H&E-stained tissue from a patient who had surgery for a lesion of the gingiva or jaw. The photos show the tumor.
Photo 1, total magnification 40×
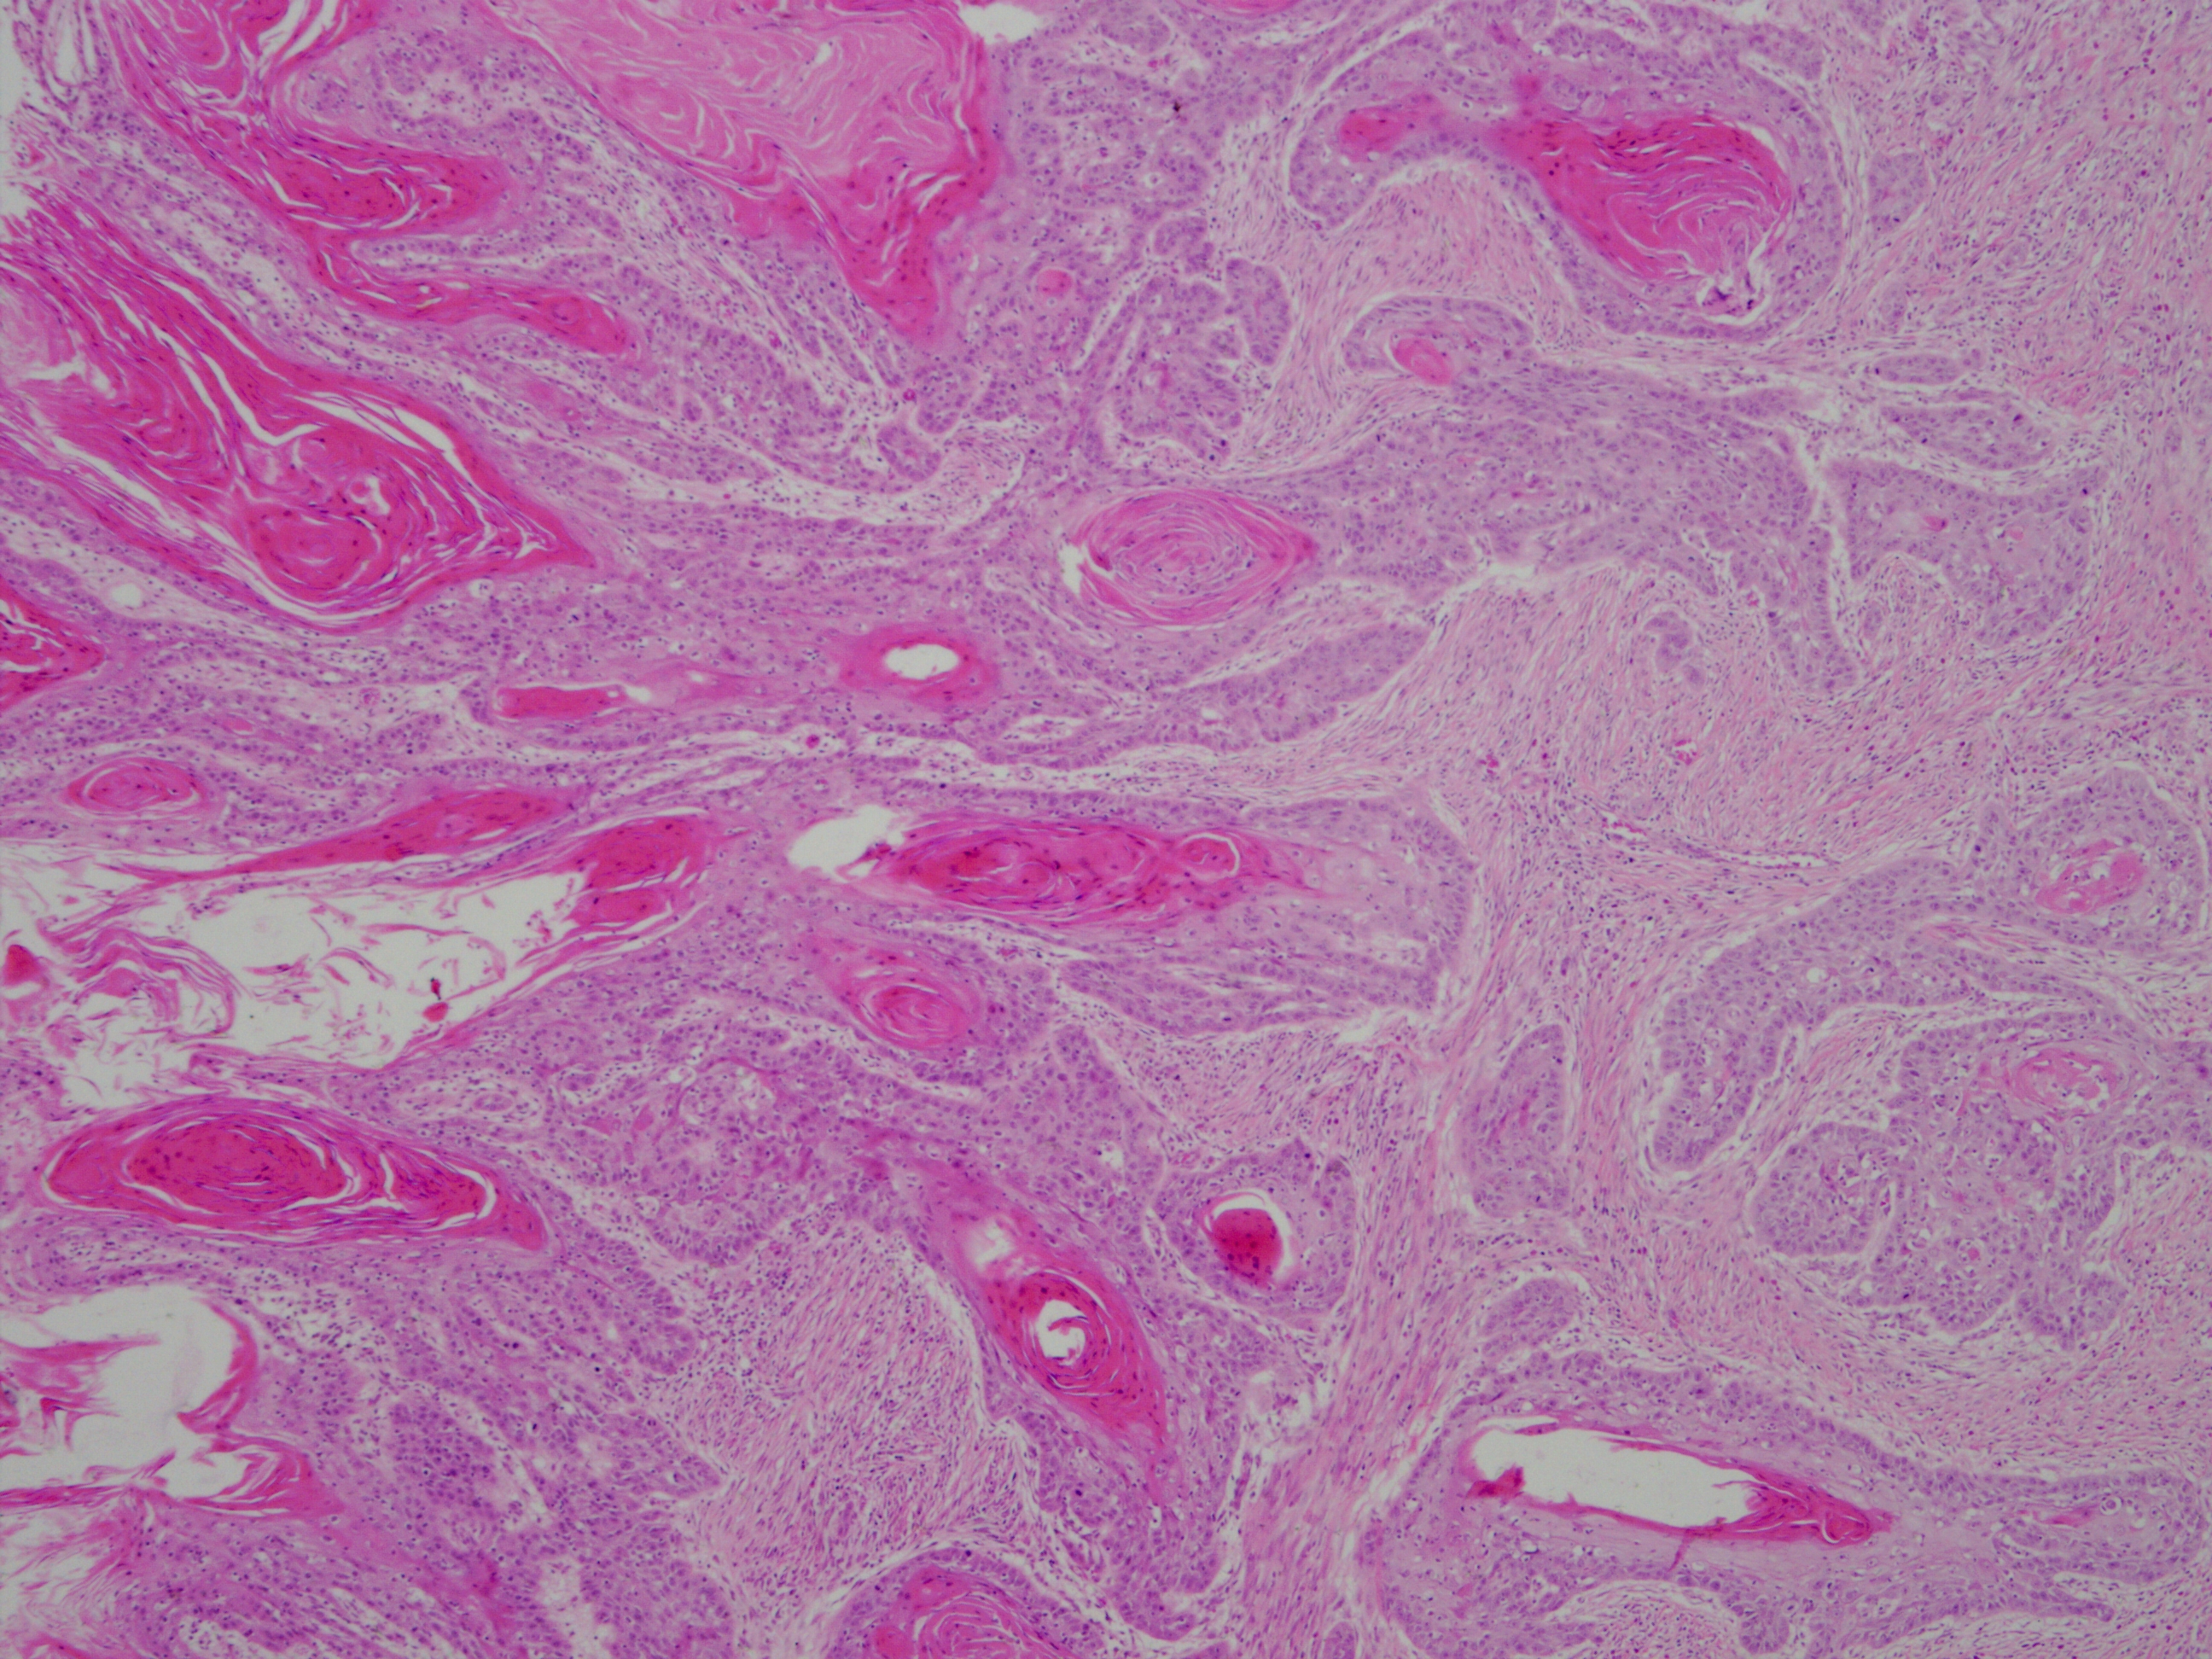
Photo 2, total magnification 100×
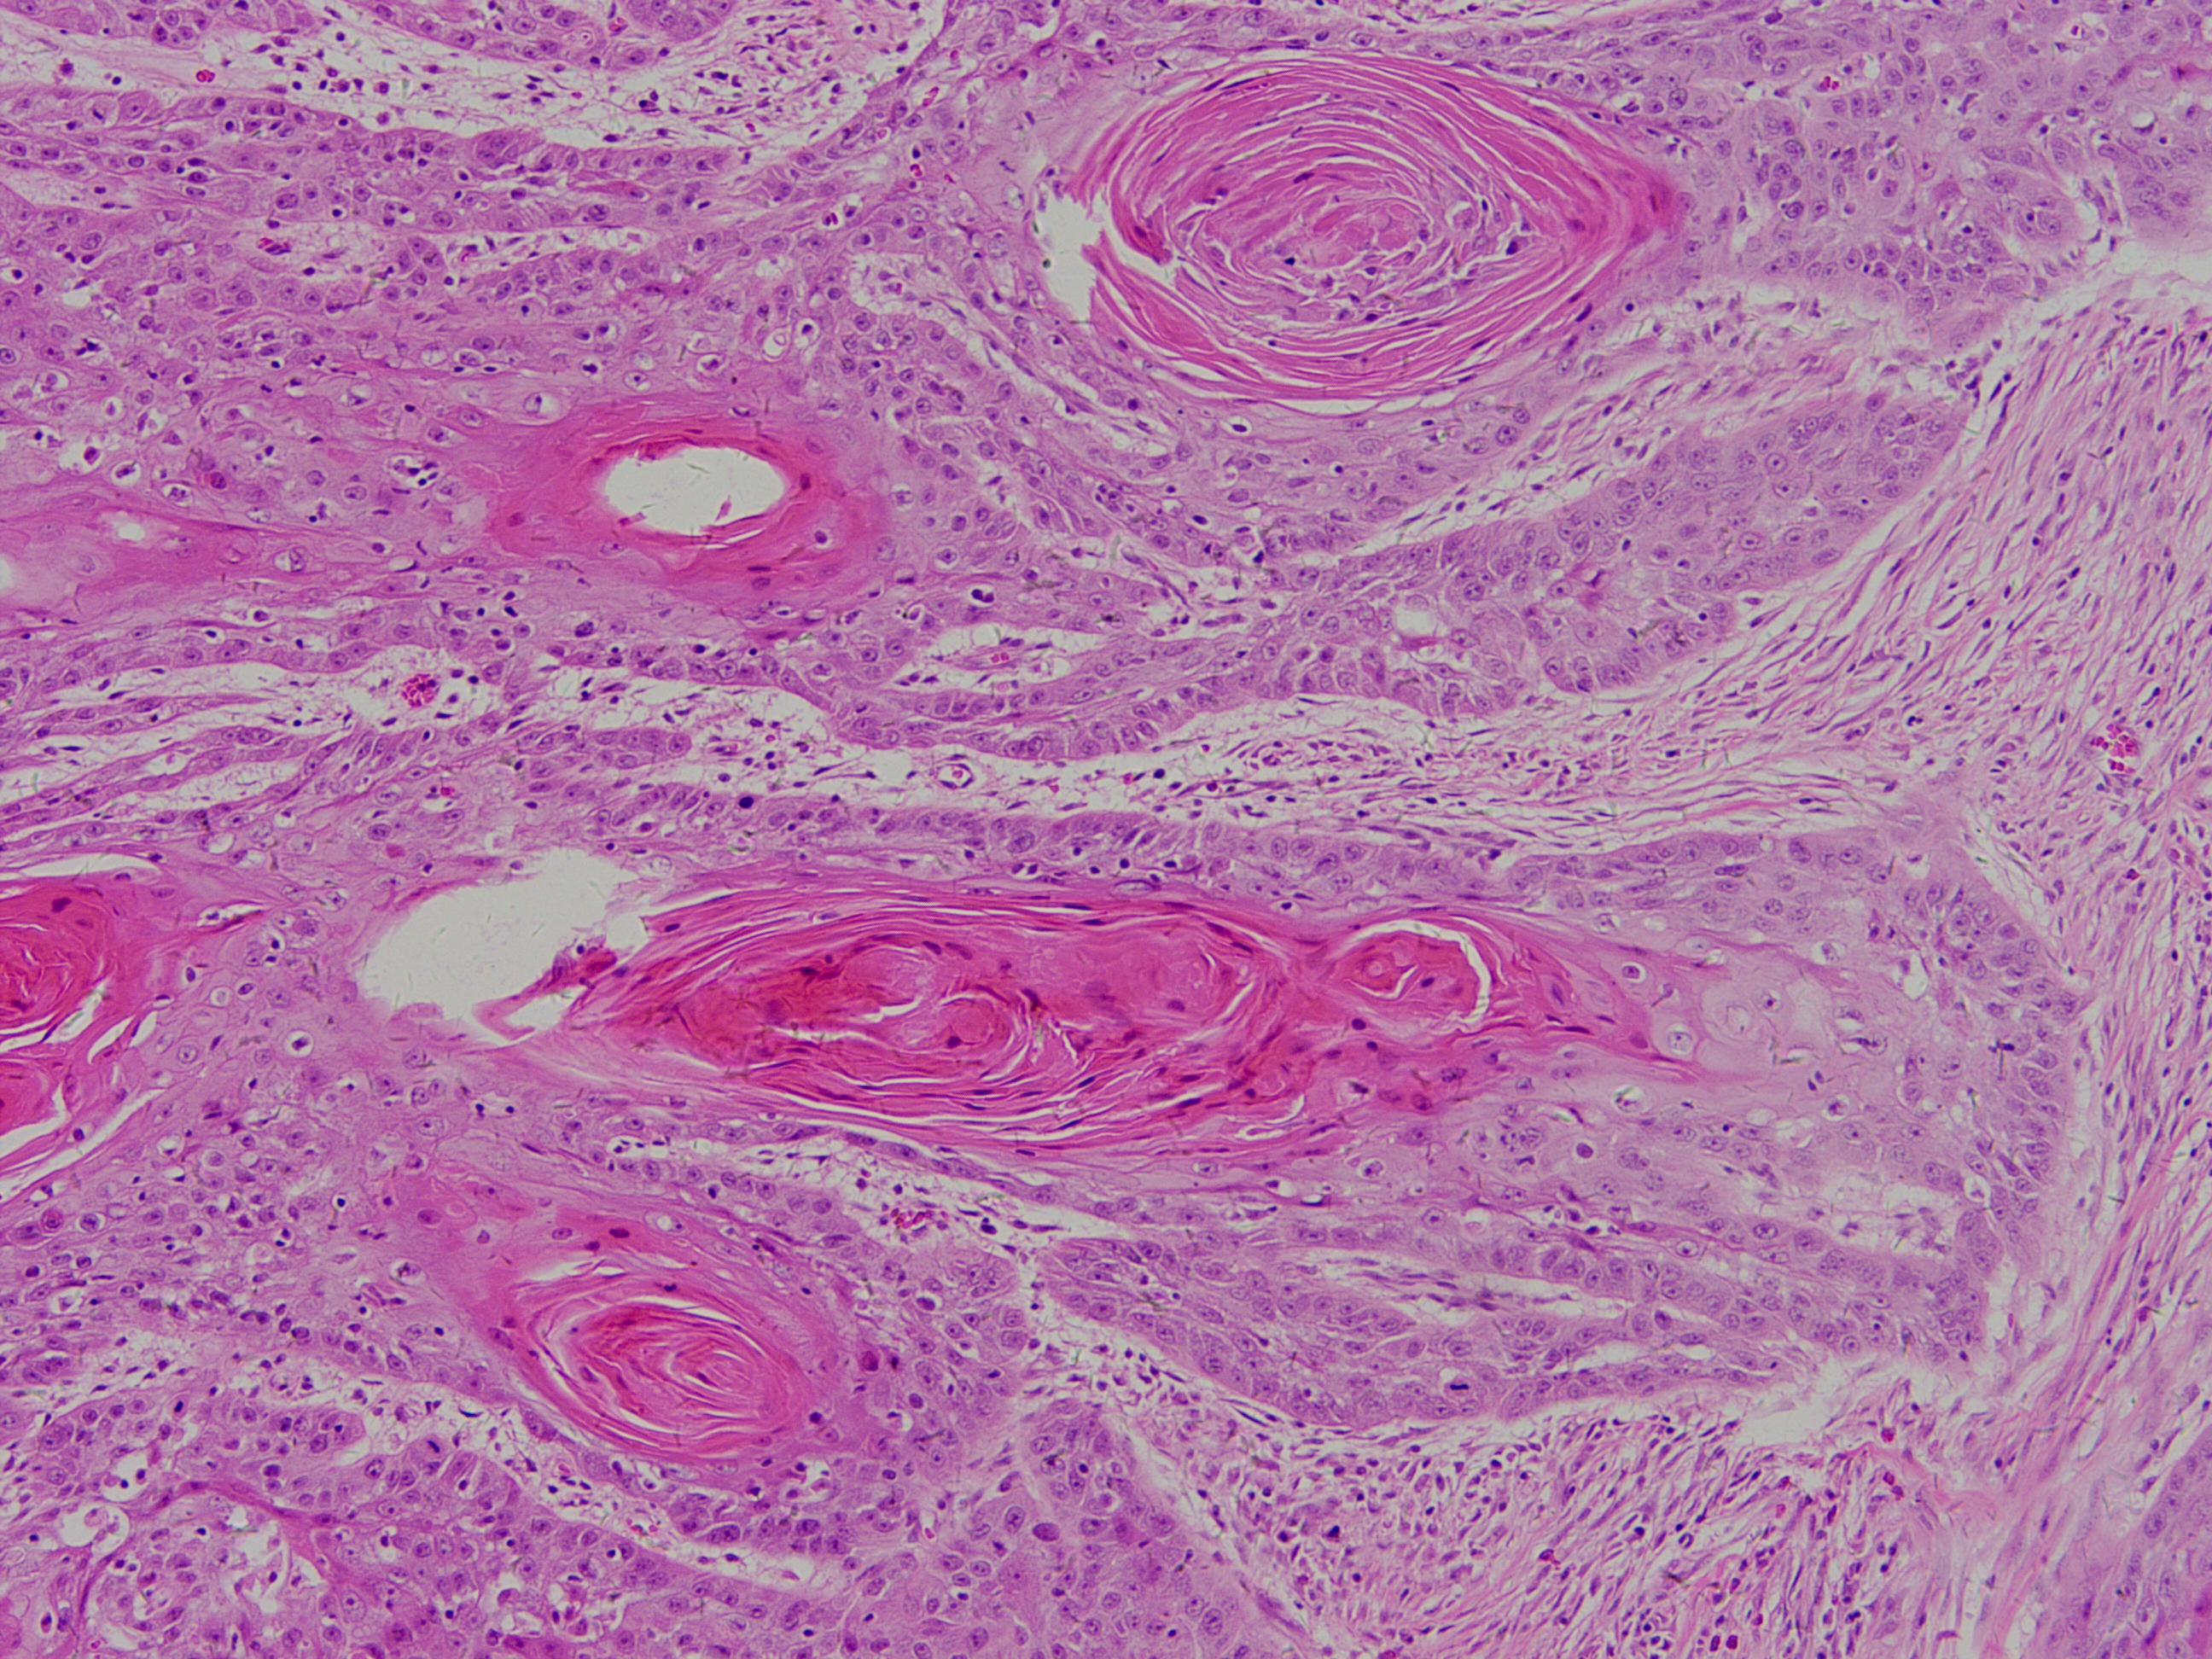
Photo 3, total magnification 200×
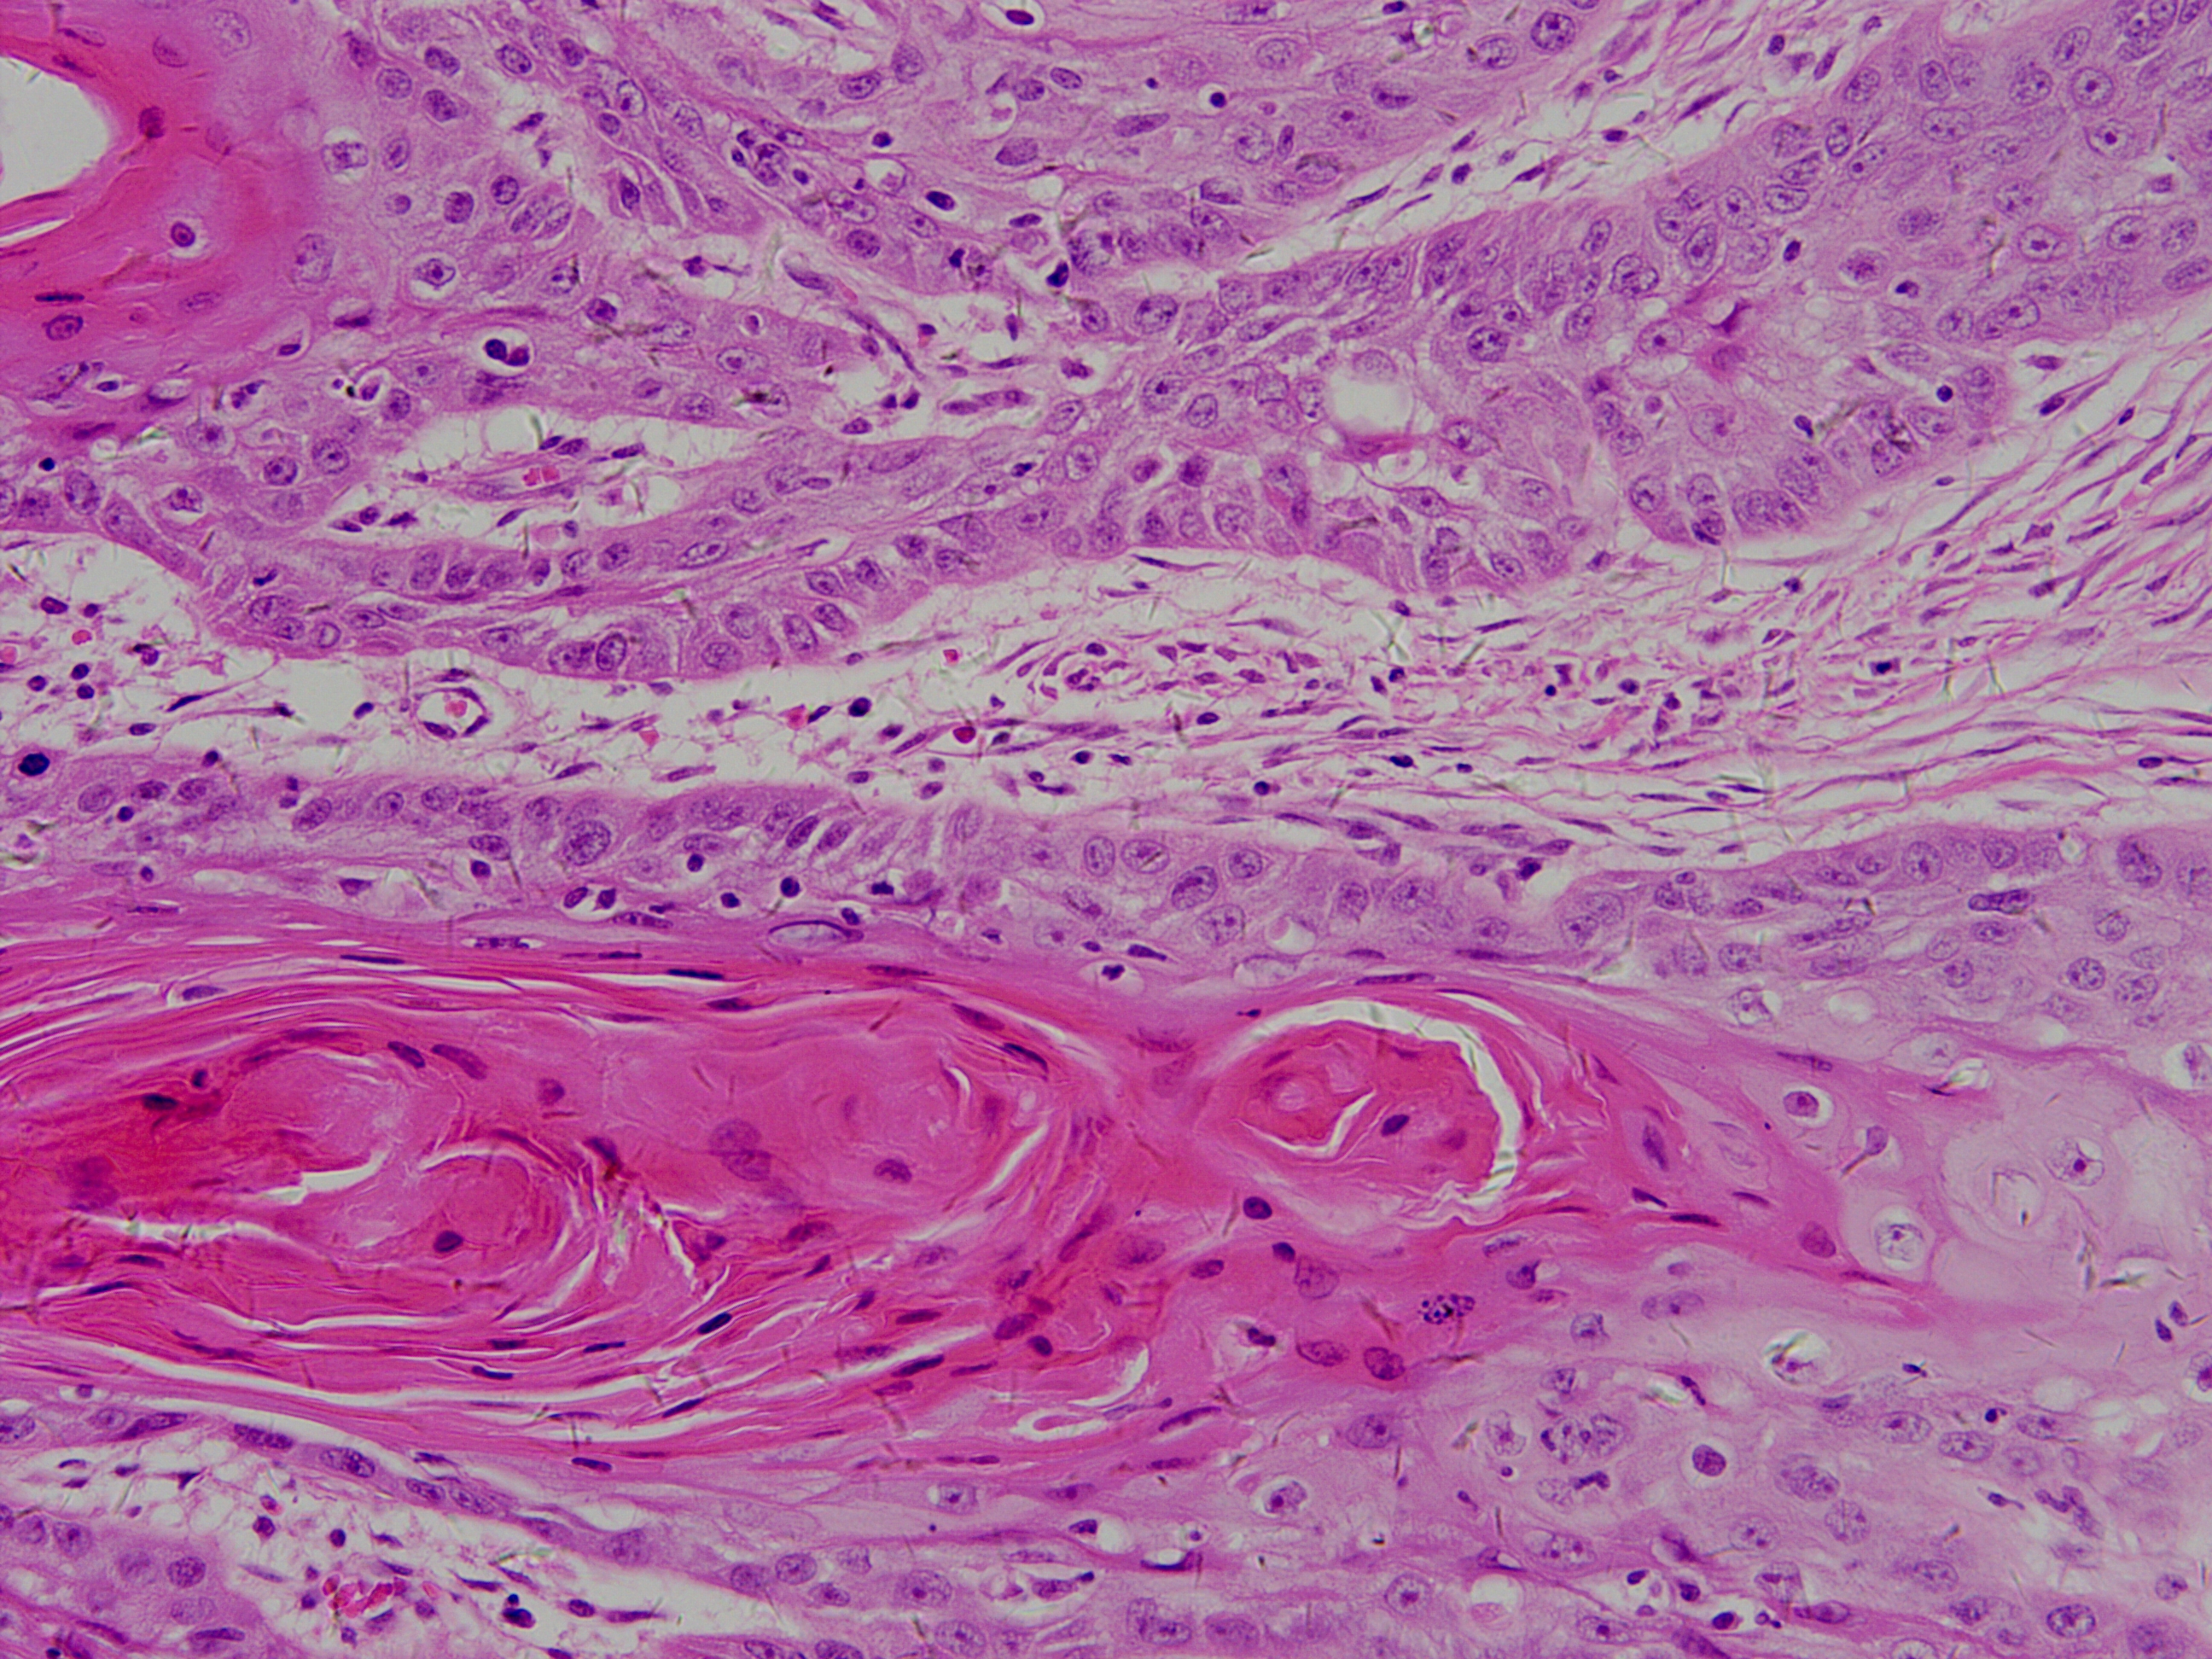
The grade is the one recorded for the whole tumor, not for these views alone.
{"diagnosis": "oral squamous cell carcinoma", "differentiation": "well differentiated"}